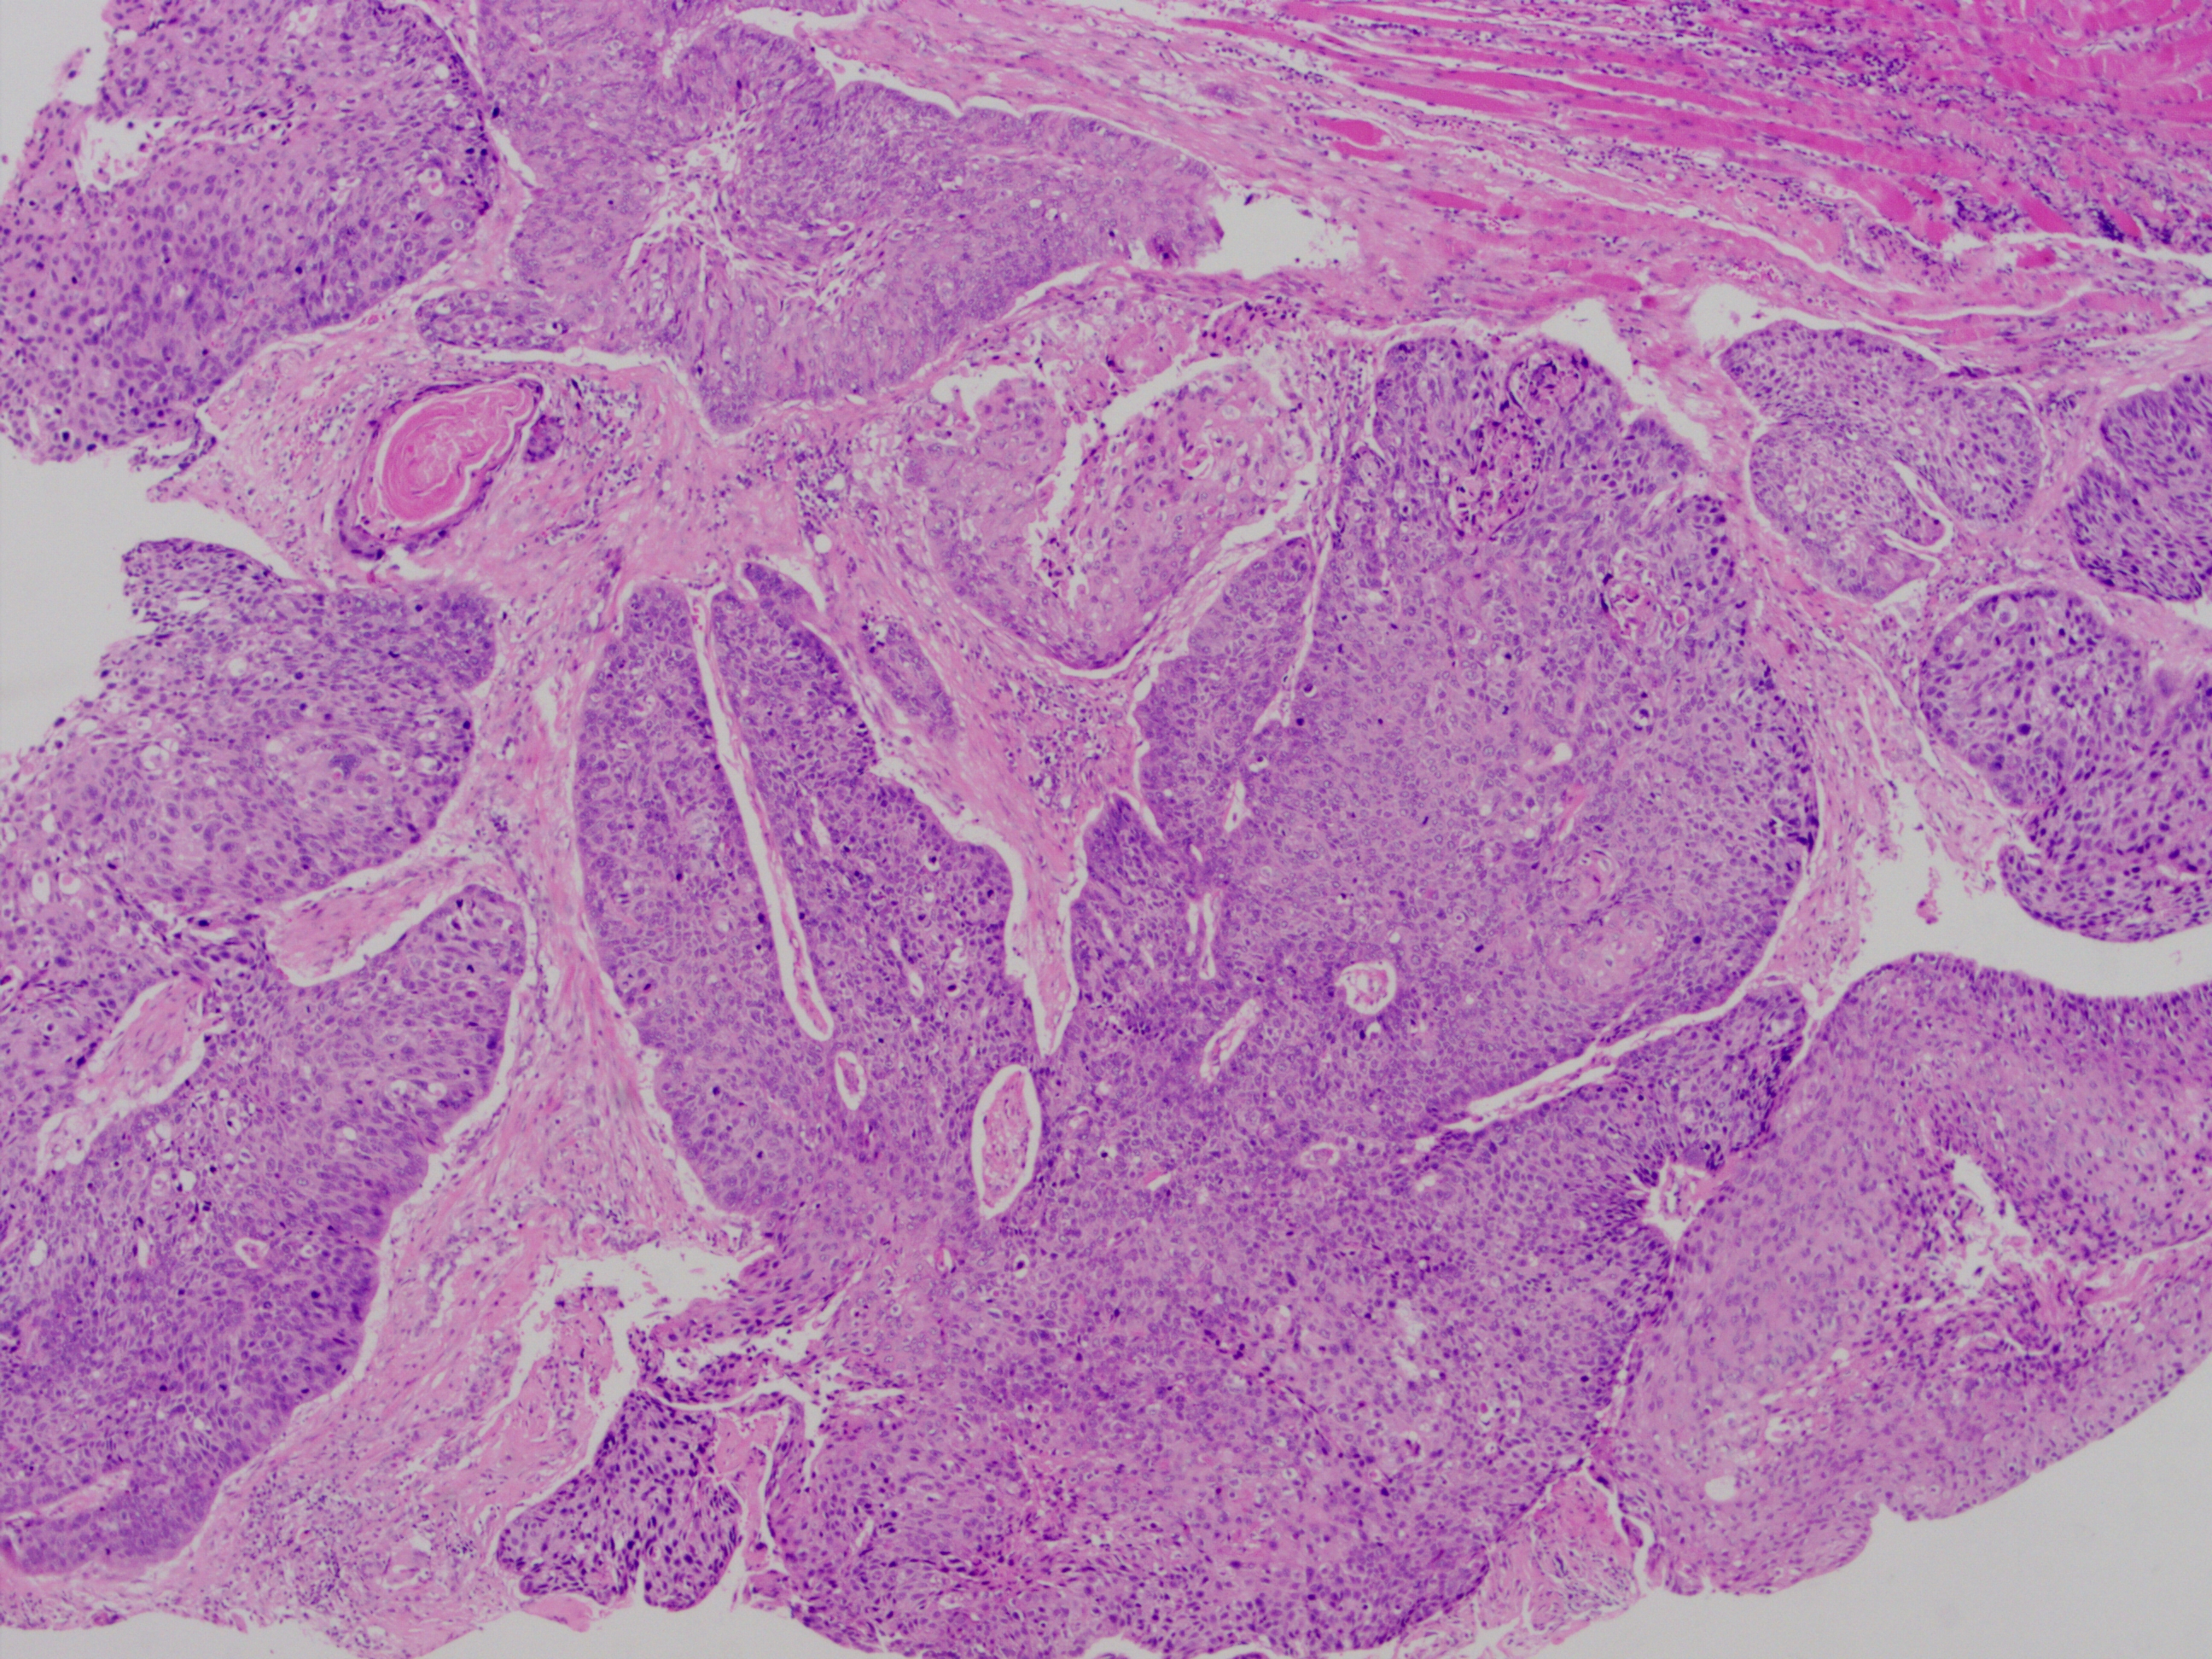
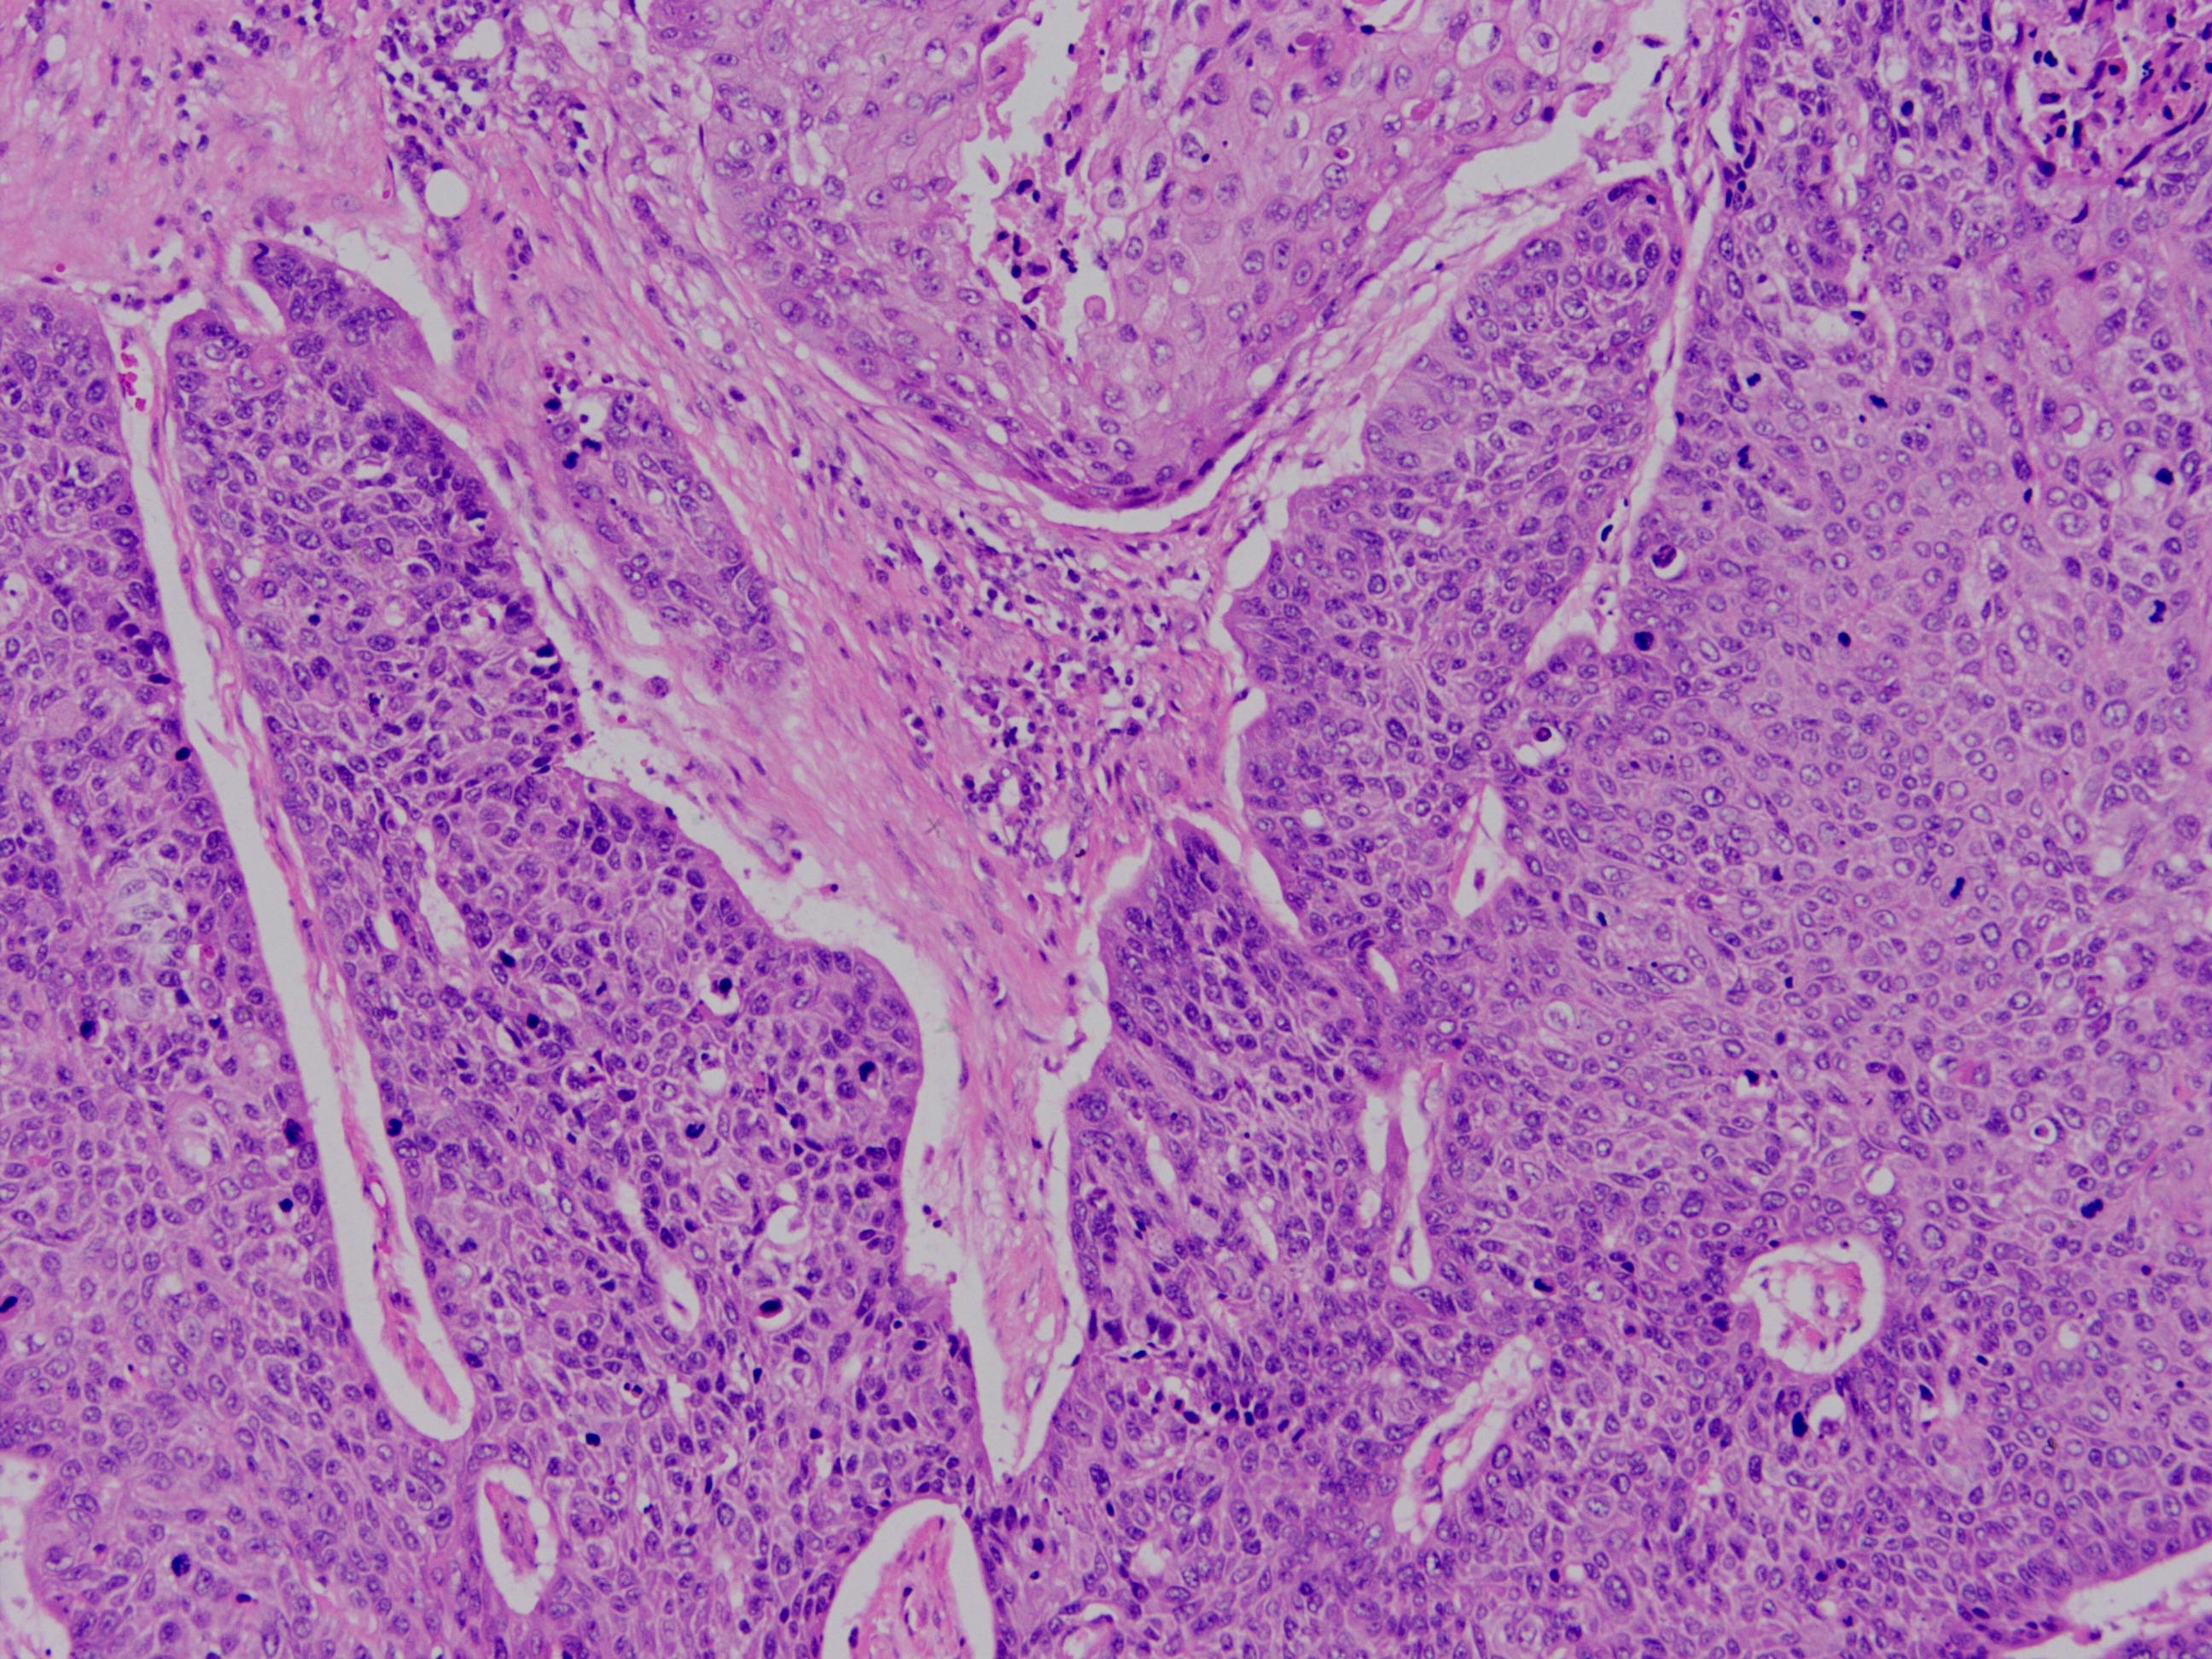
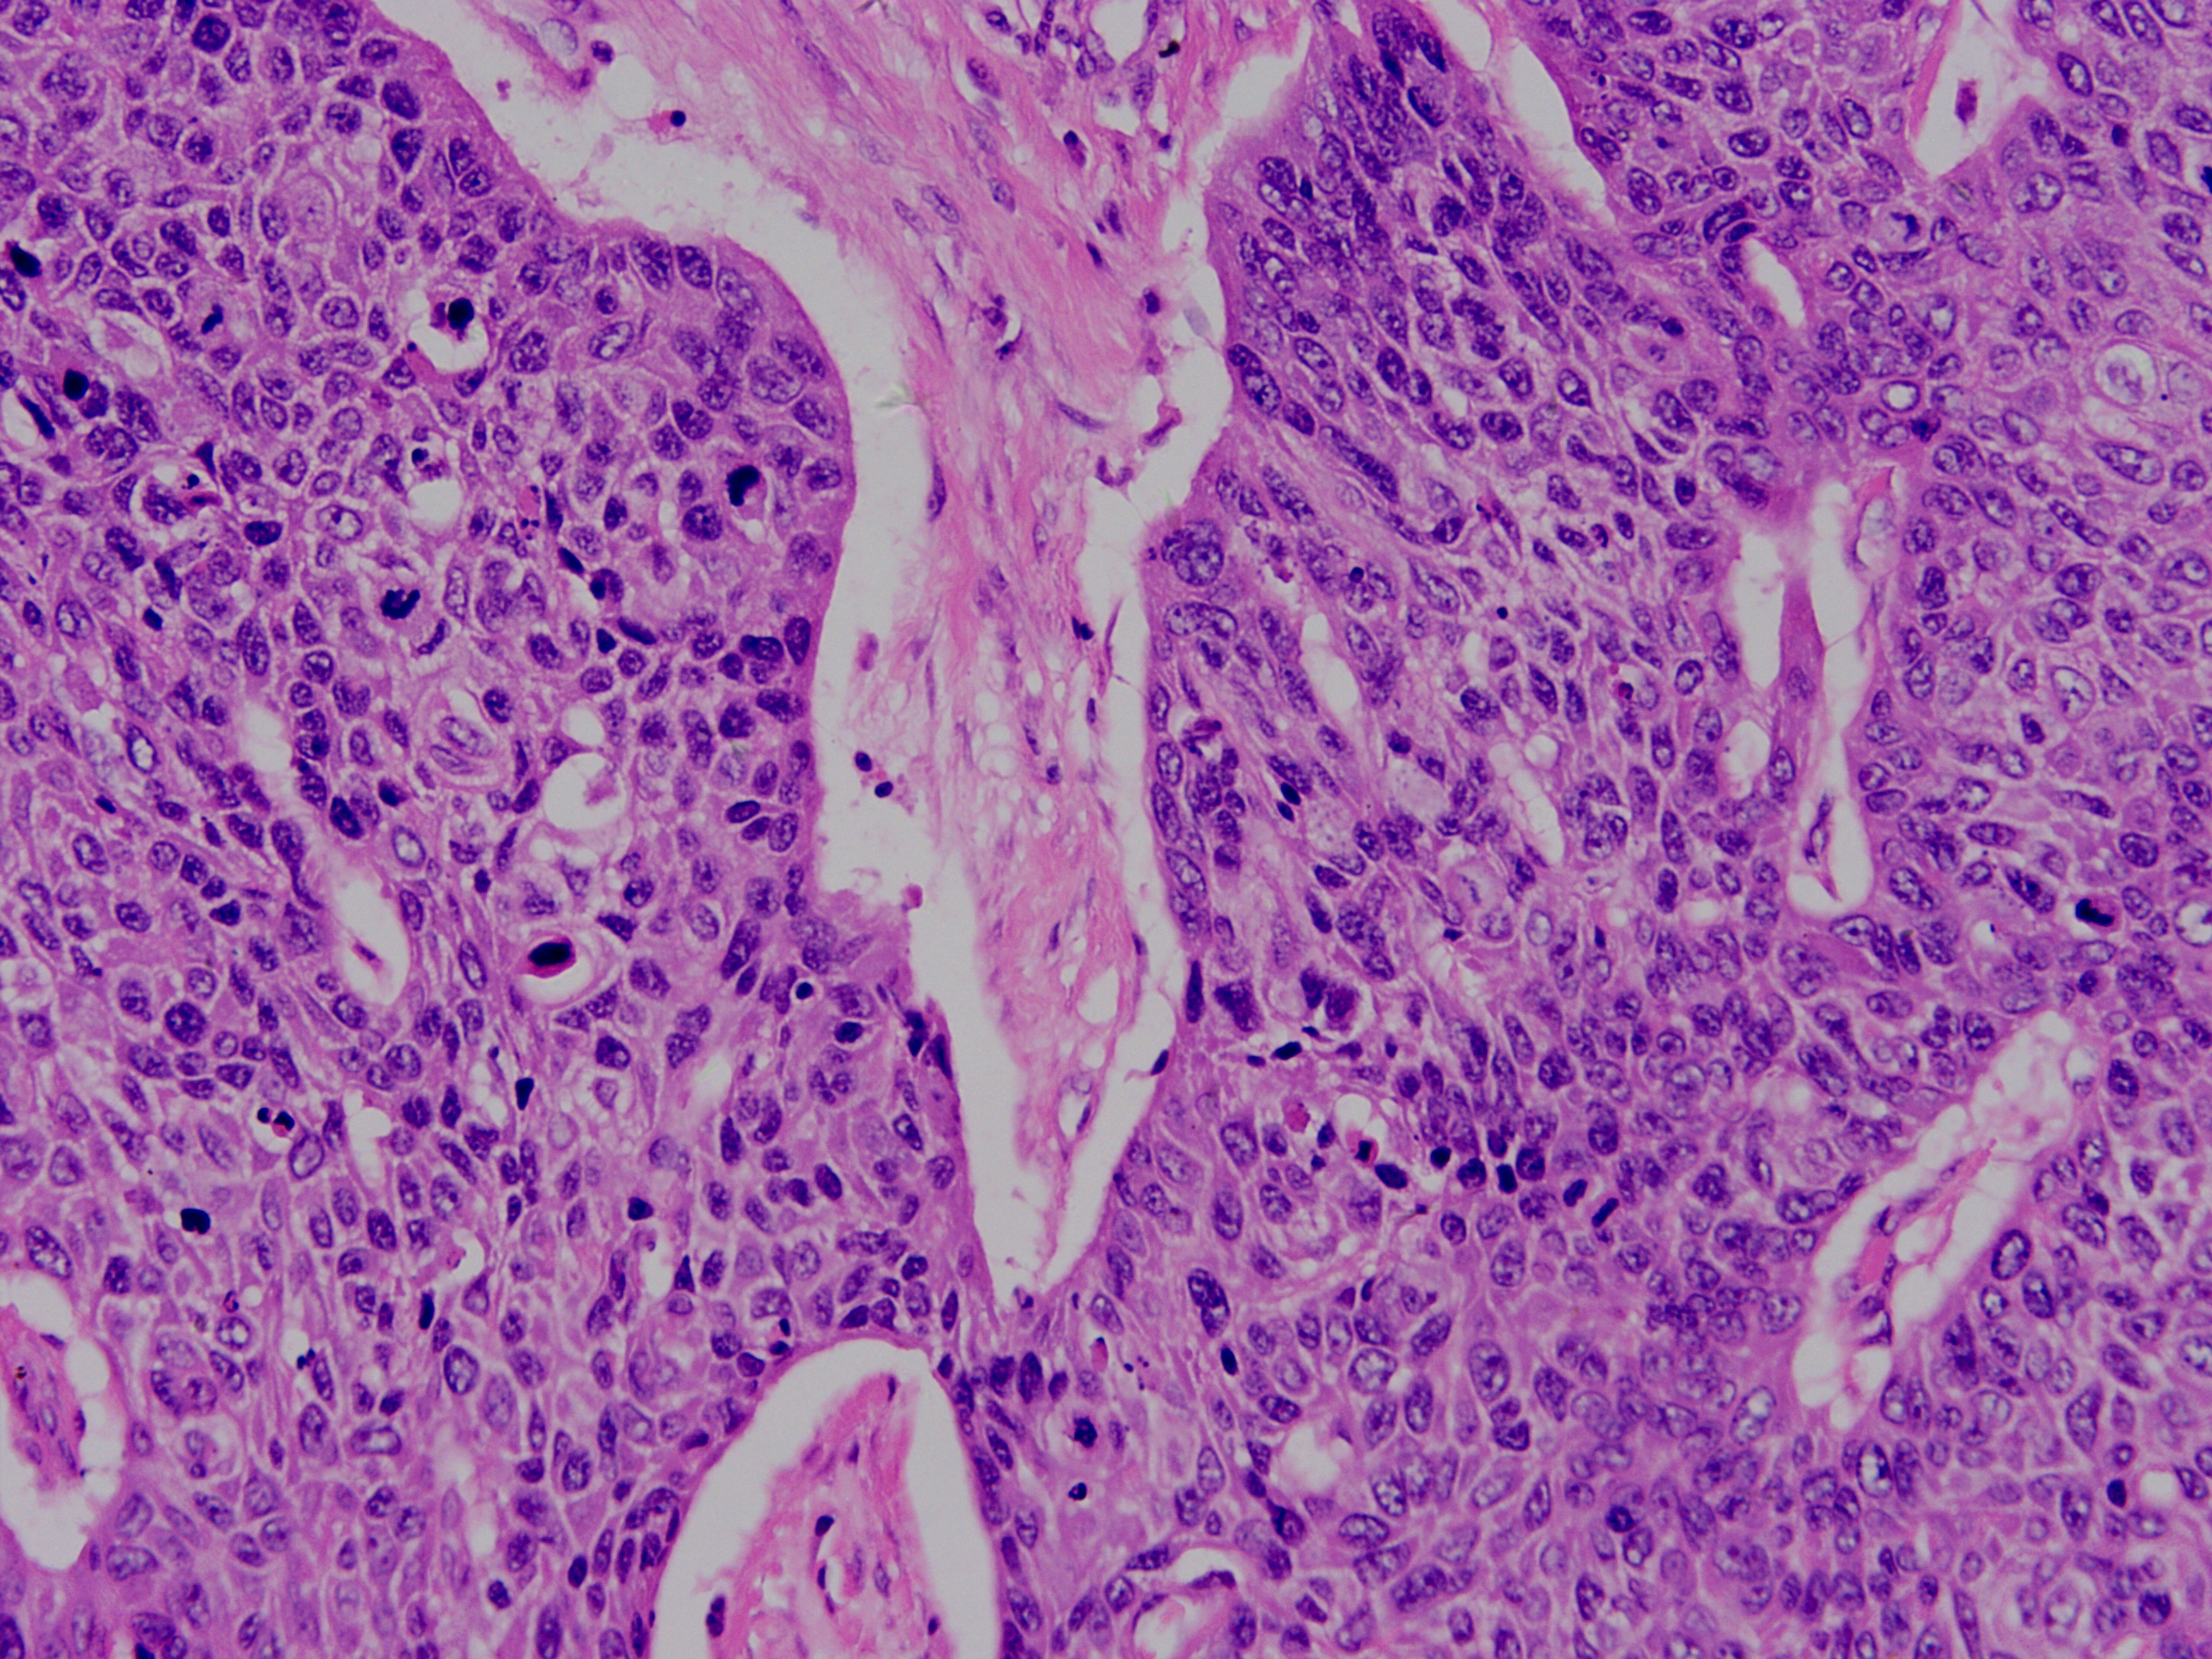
H&E-stained tissue from a patient who had surgery for a lesion of the tongue. The photos show the central part of the tumor at original magnifications of x40, x100 and x200, in that order.
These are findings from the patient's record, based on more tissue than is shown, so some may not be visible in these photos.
Pathology gave a diagnosis of squamous cell carcinoma (SCC), moderately differentiated. The patient's record lists vascular invasion and regional lymph node metastasis. The record does not list perineural invasion (PNI). The resection margin was clear of tumor.